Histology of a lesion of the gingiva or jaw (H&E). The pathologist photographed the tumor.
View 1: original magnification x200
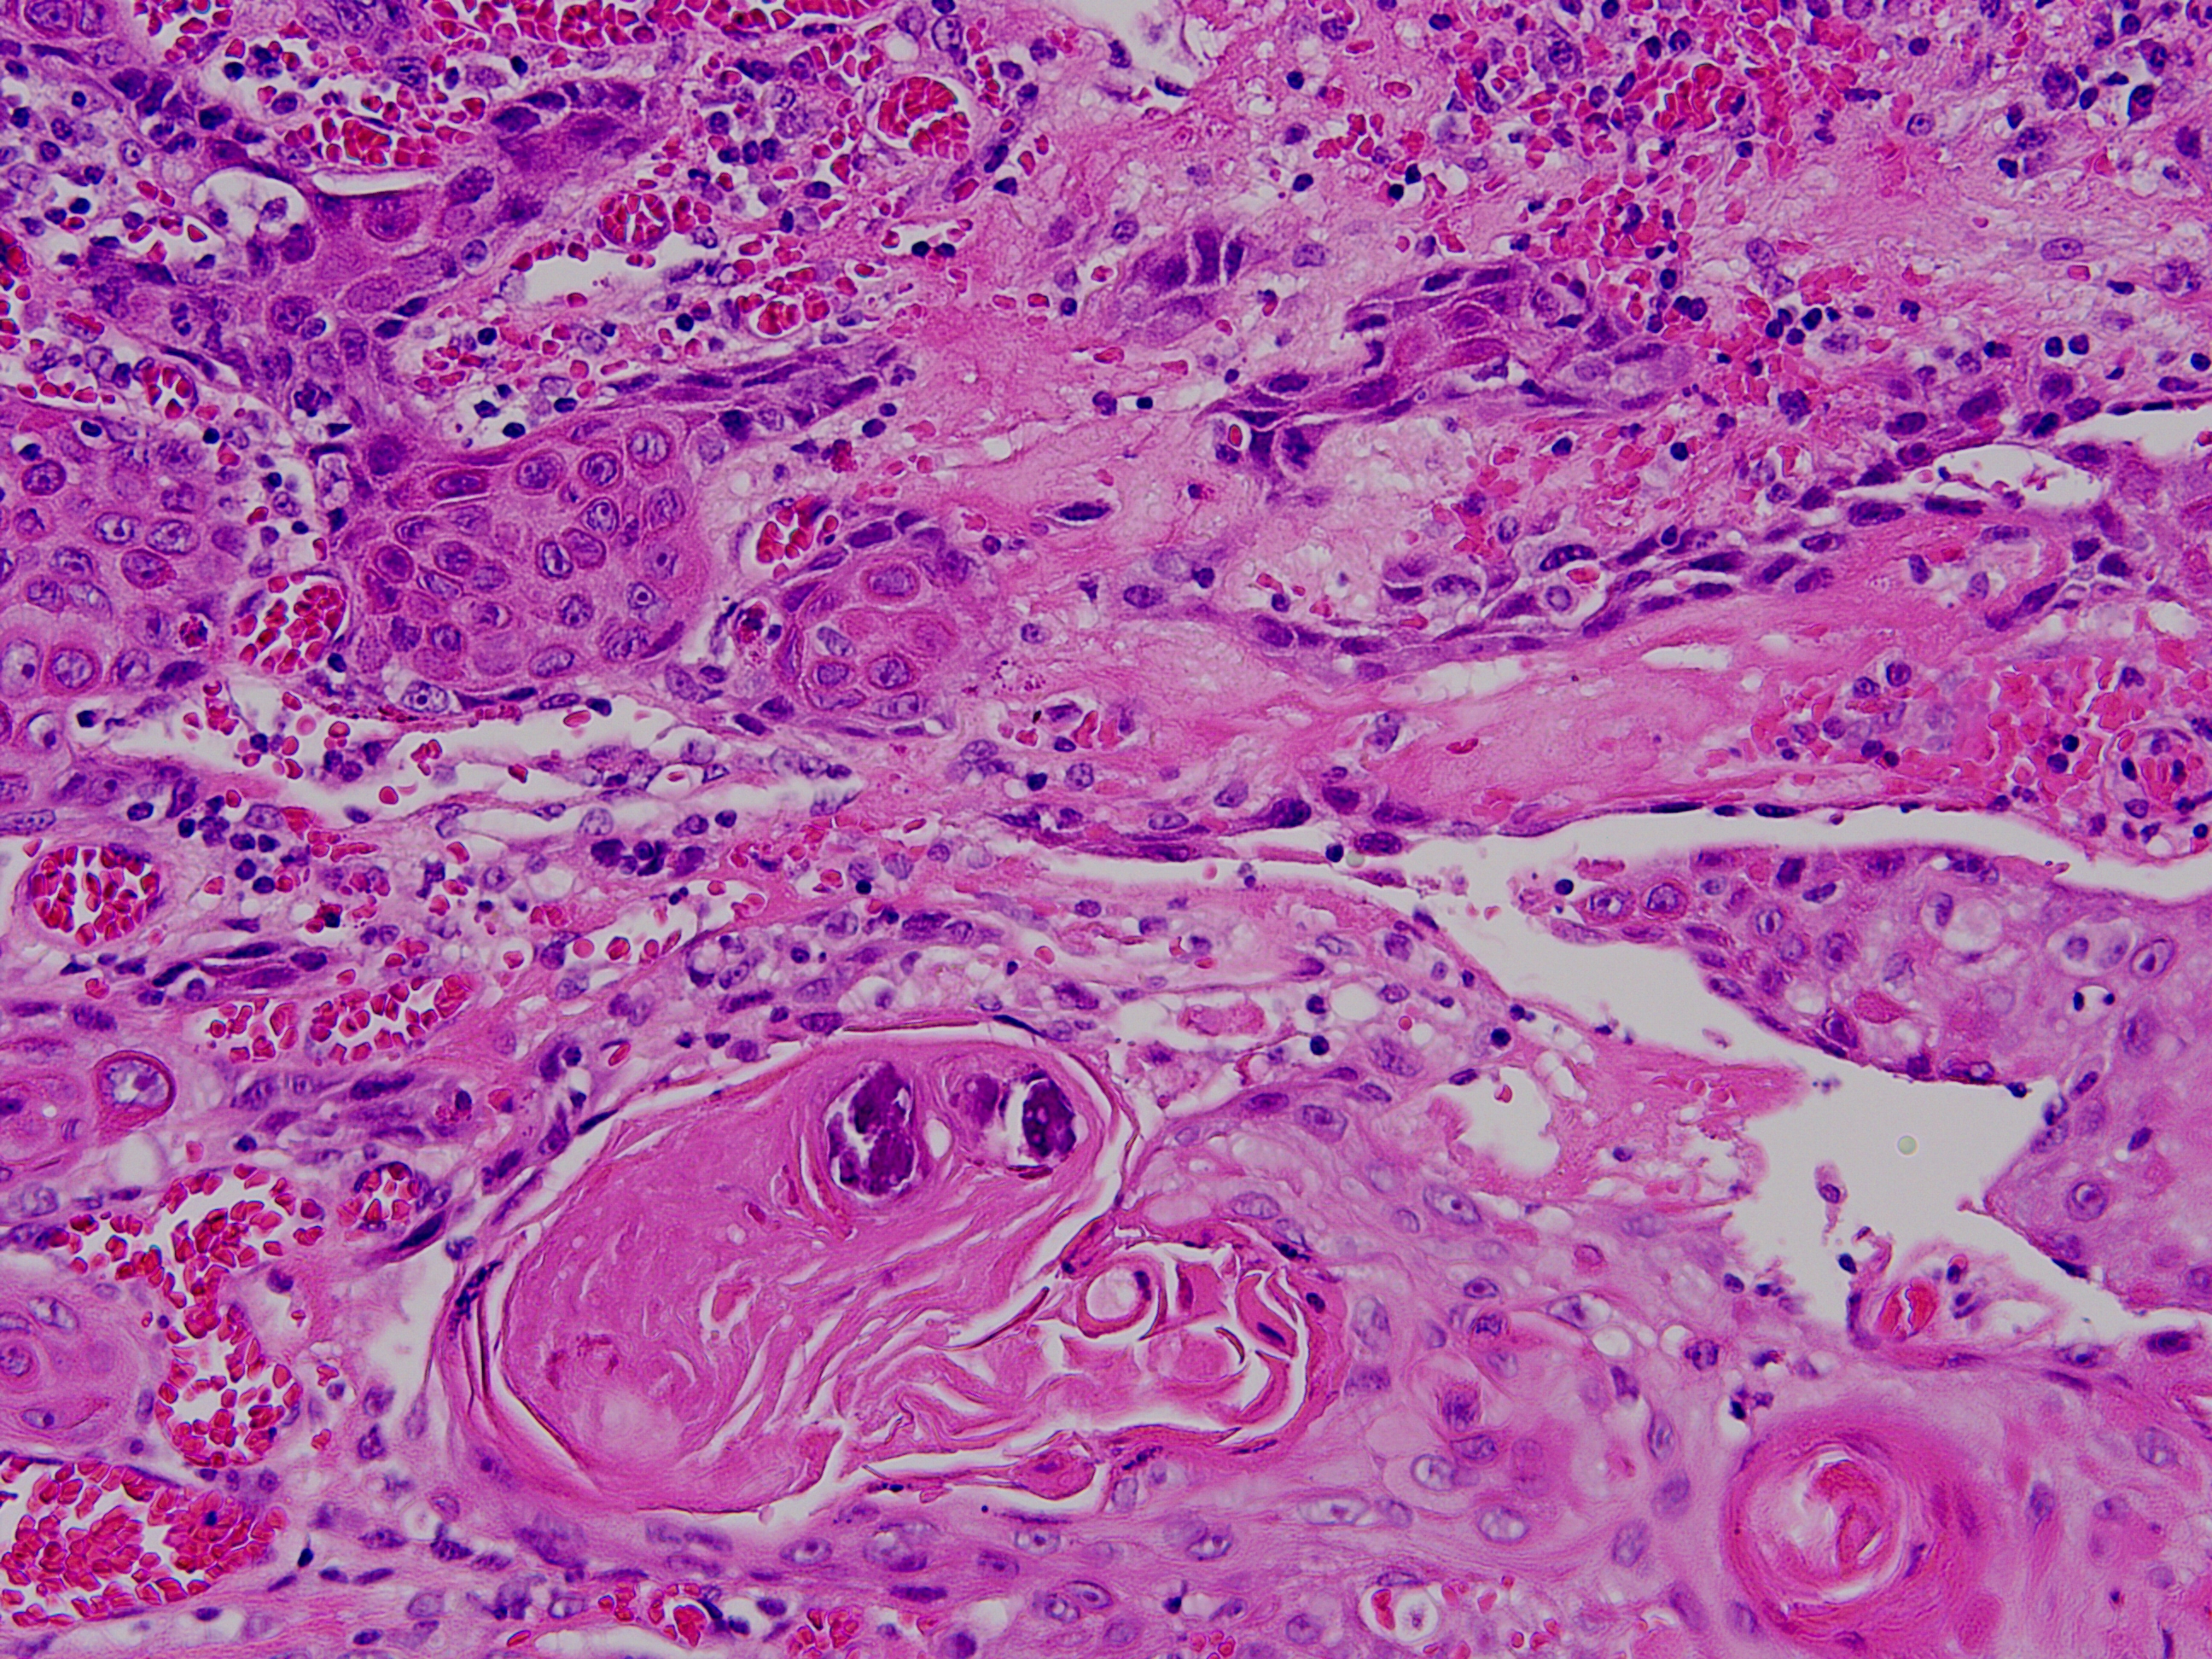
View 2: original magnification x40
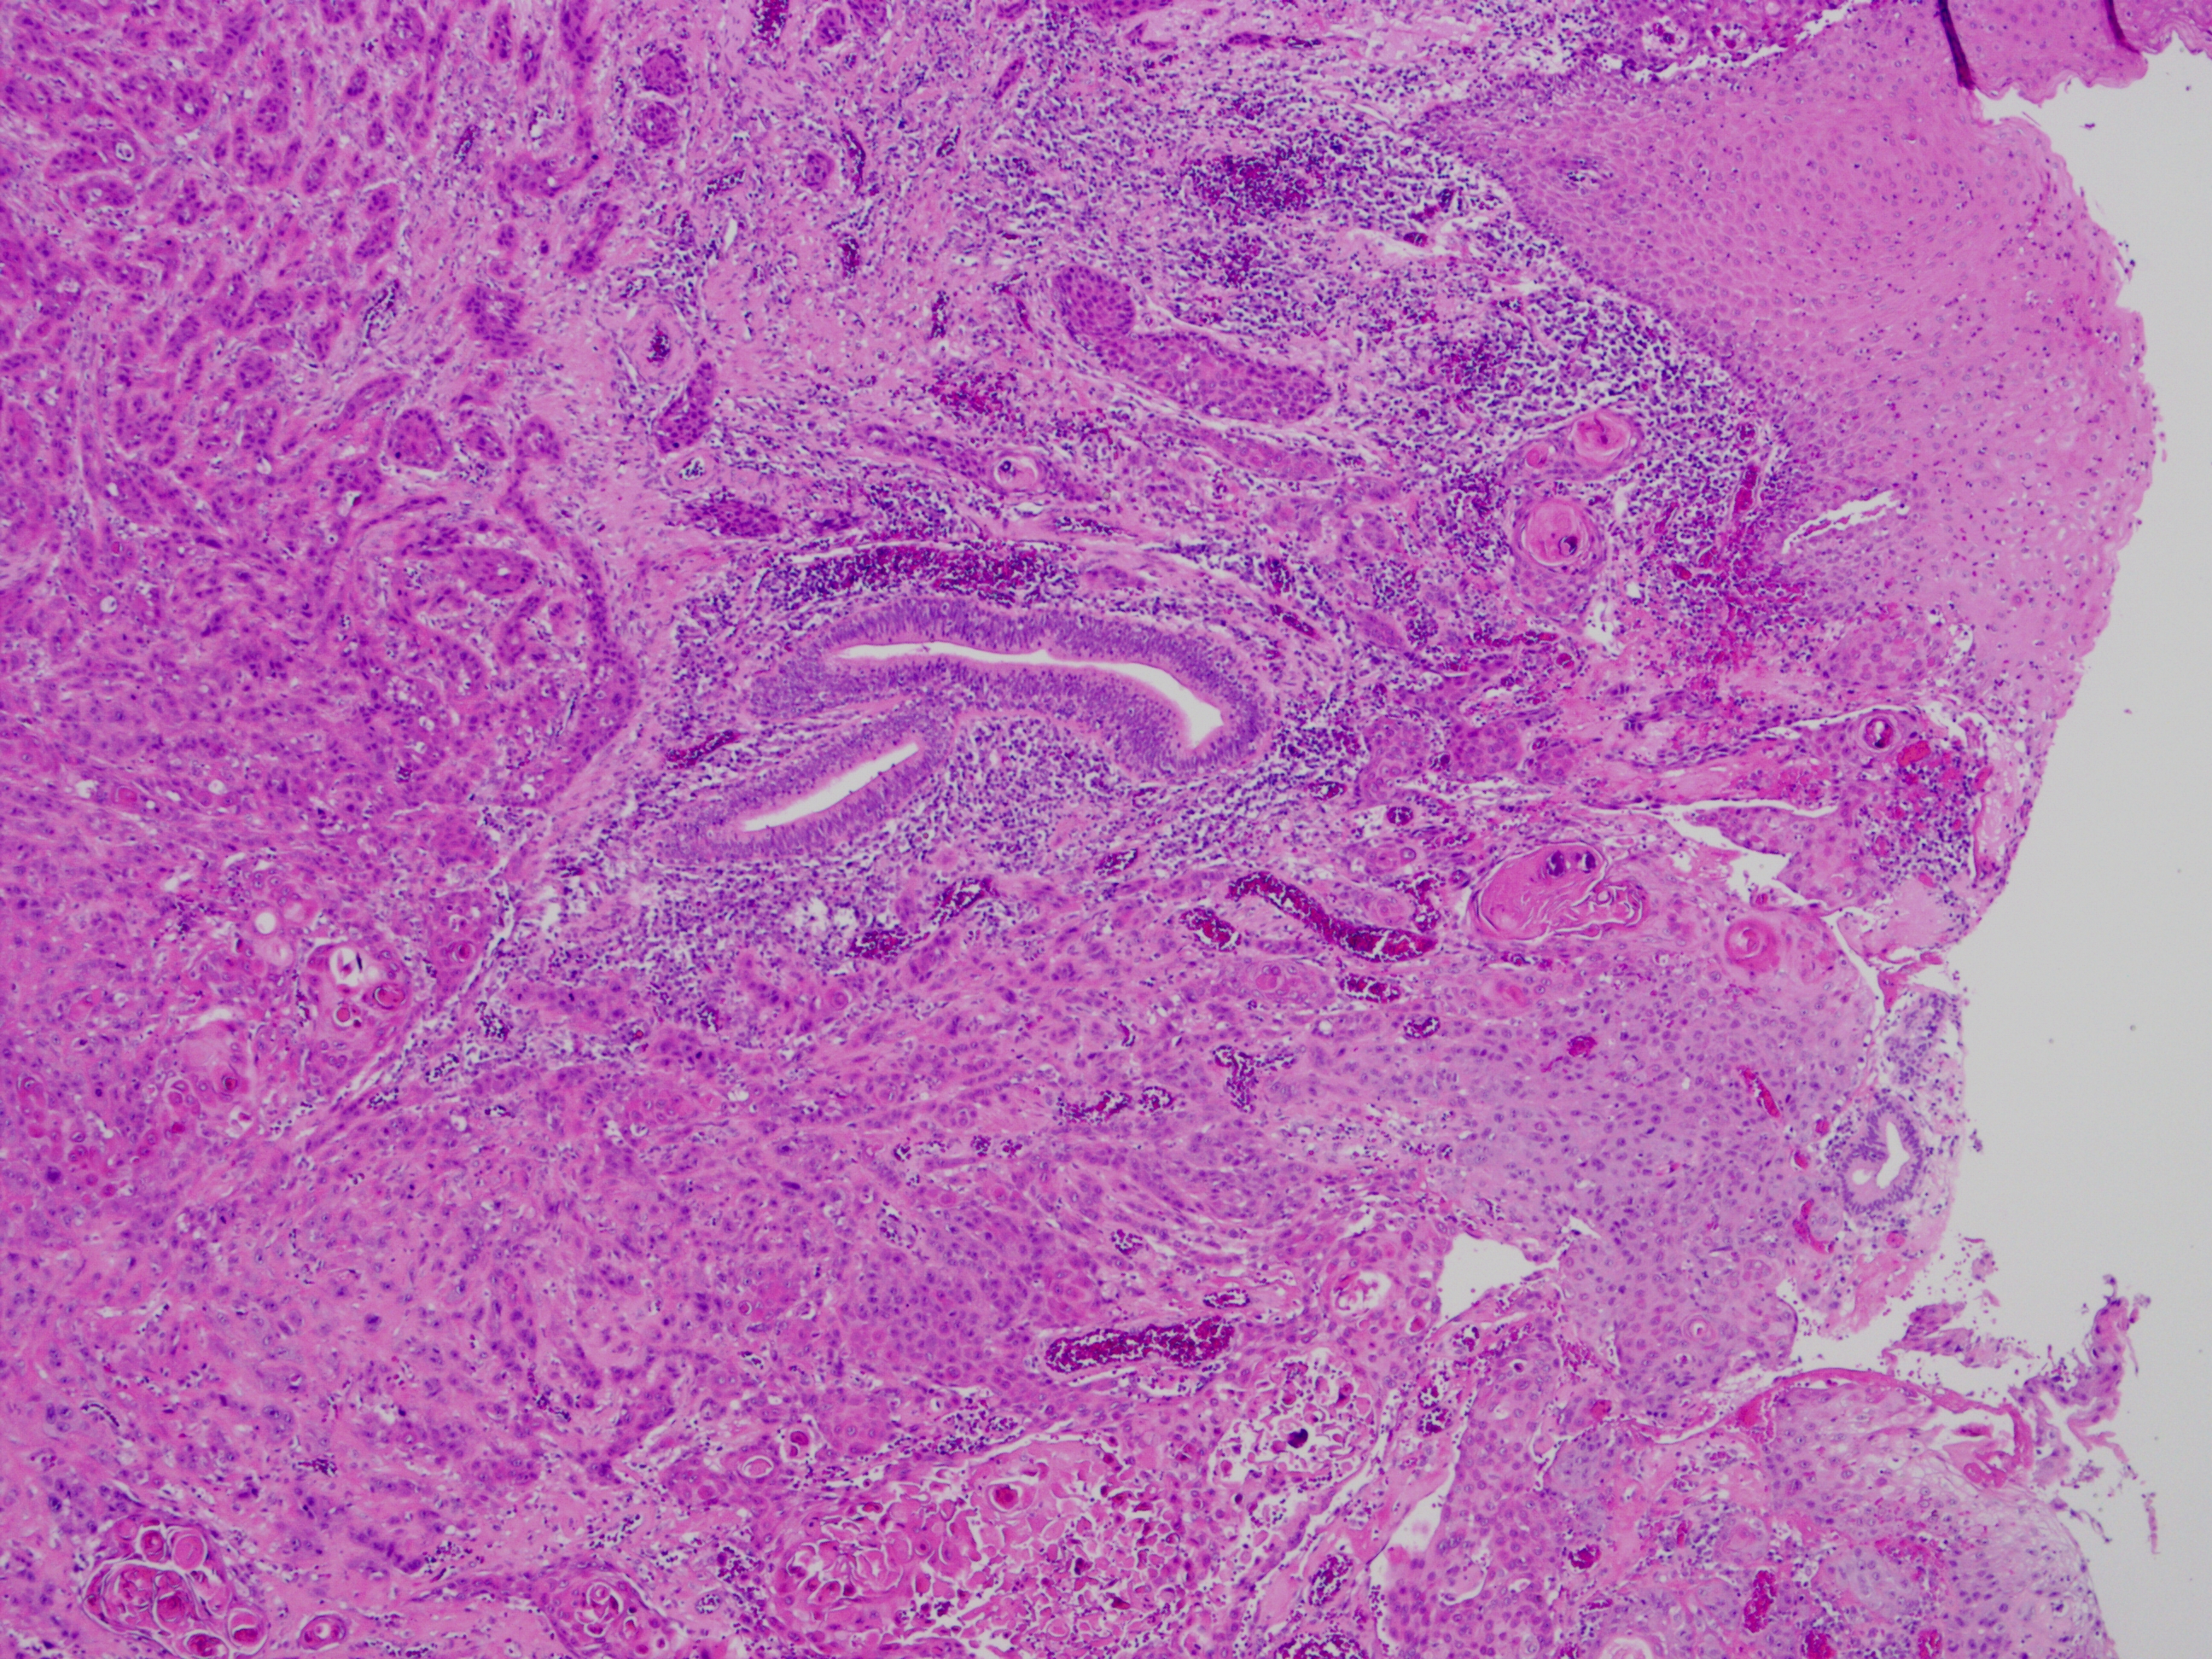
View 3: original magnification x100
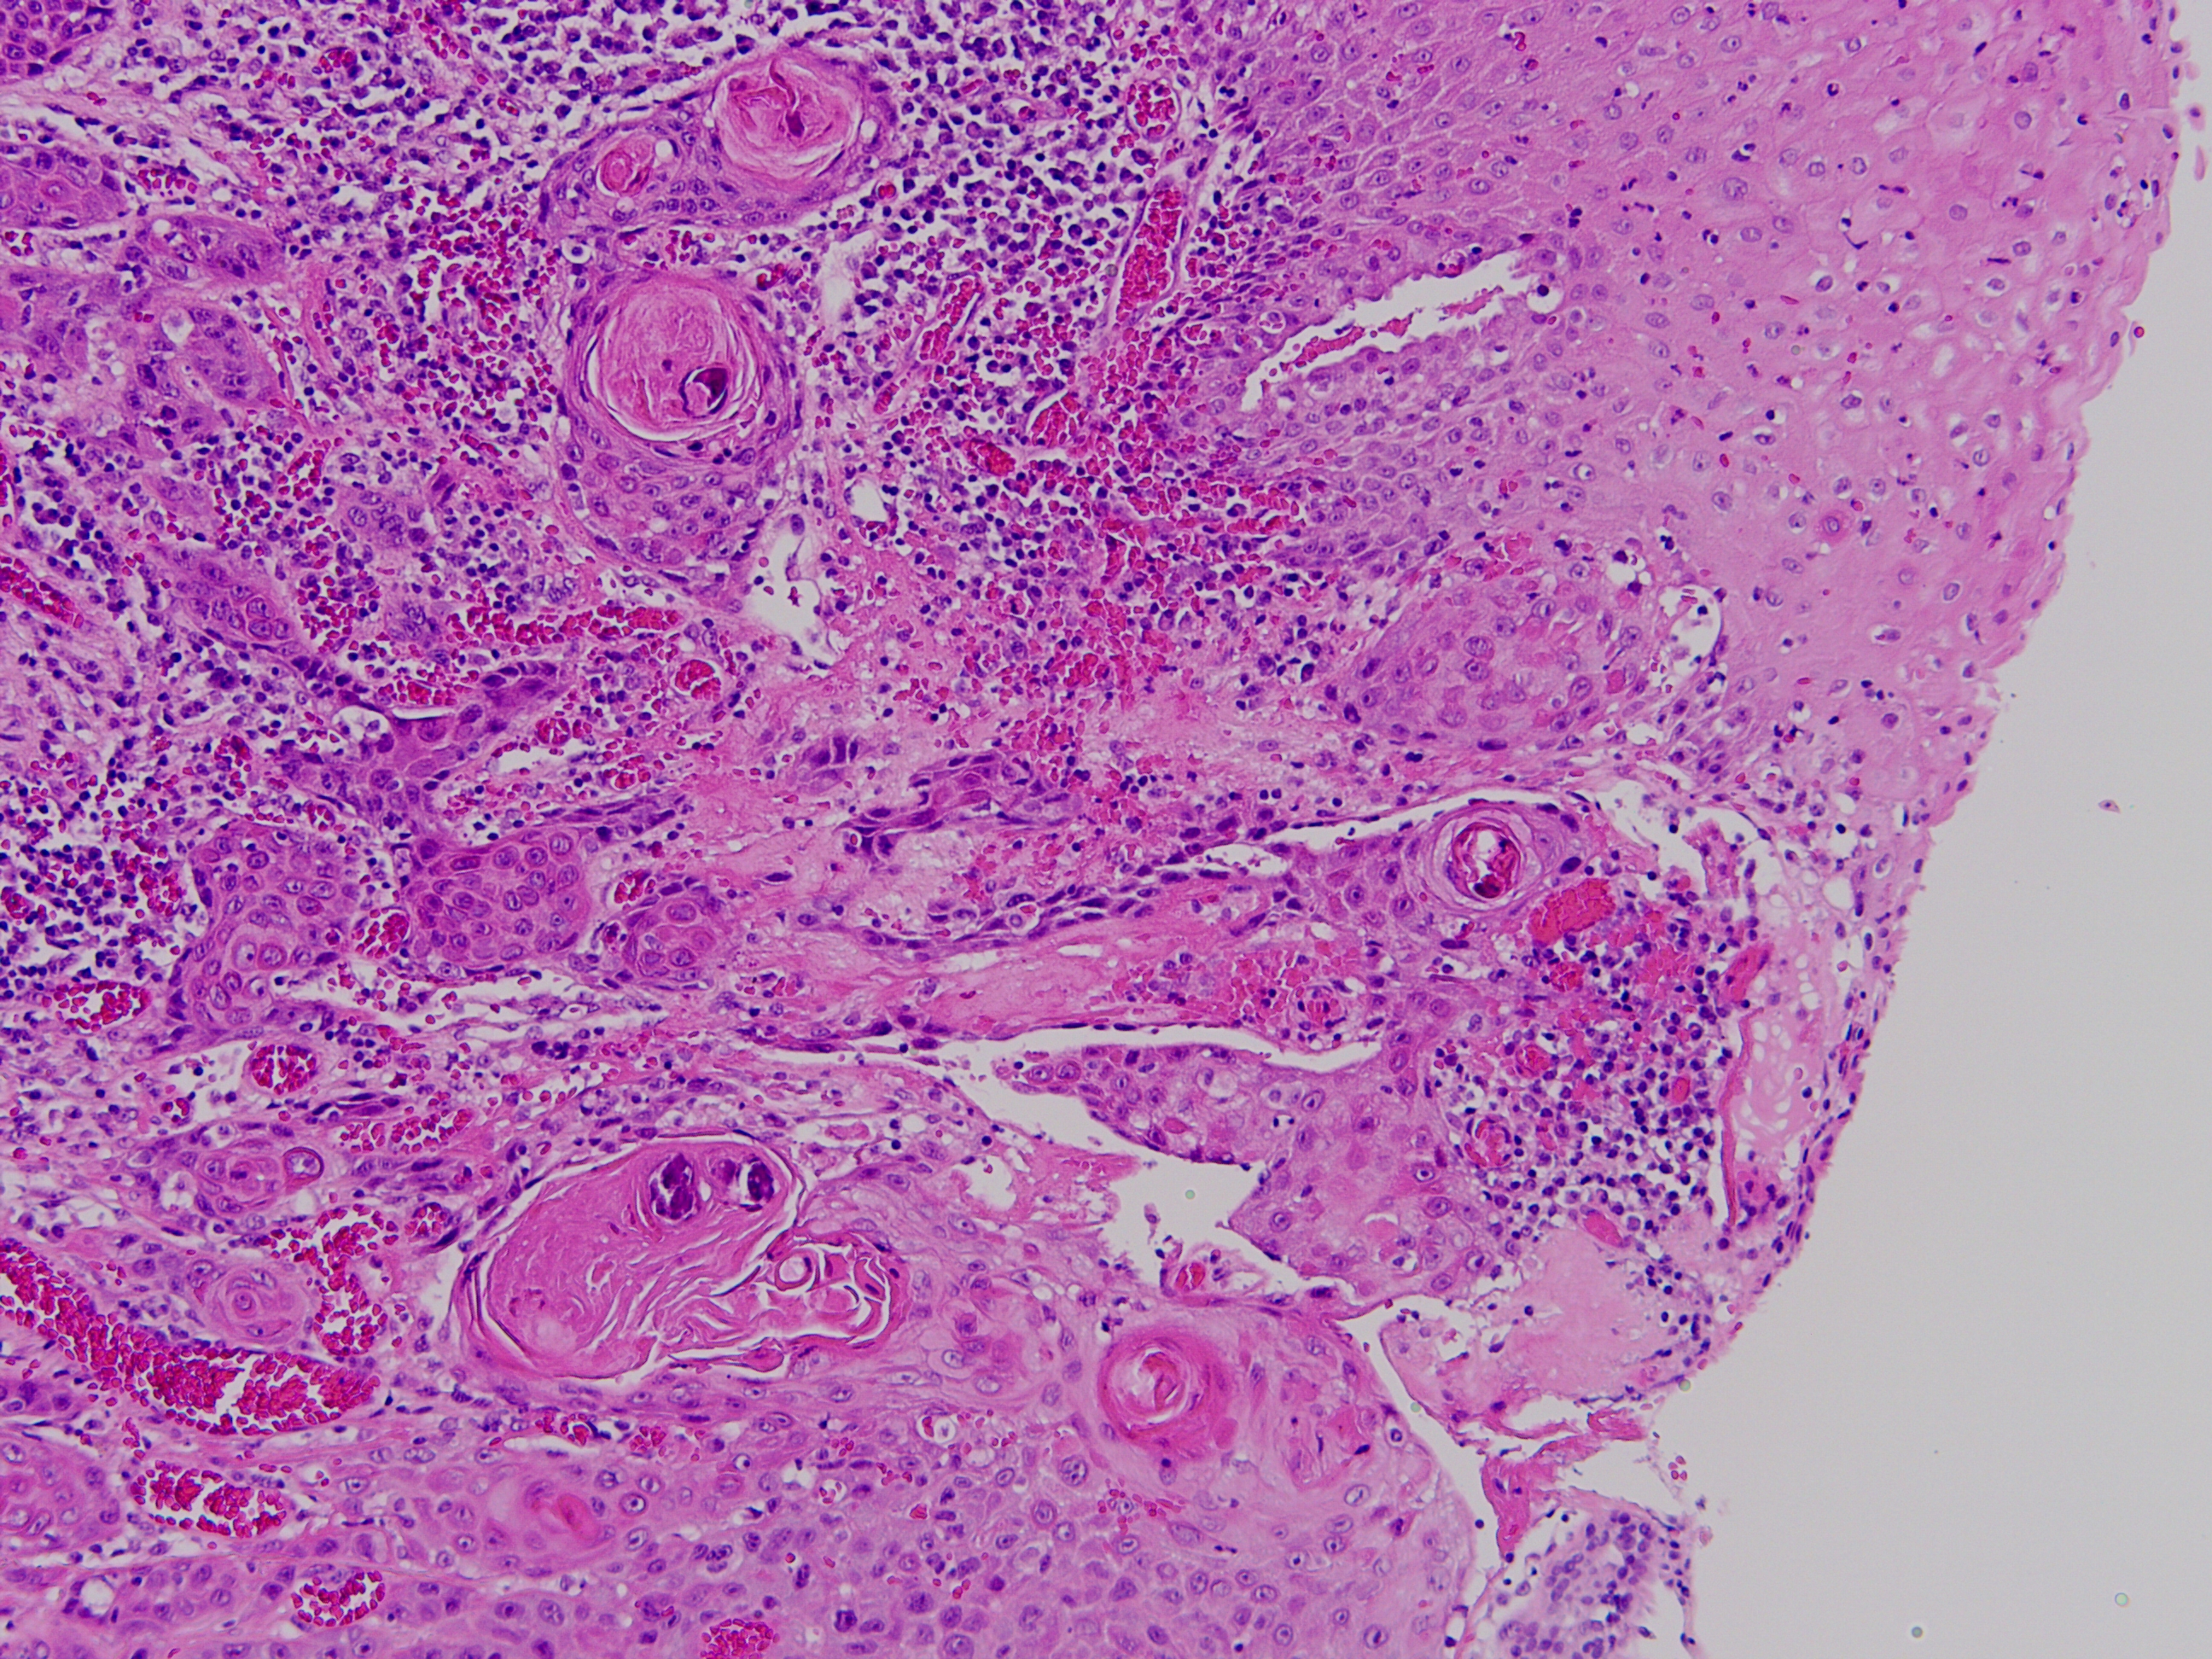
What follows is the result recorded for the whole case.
The tumor was diagnosed as squamous cell carcinoma, moderately differentiated.